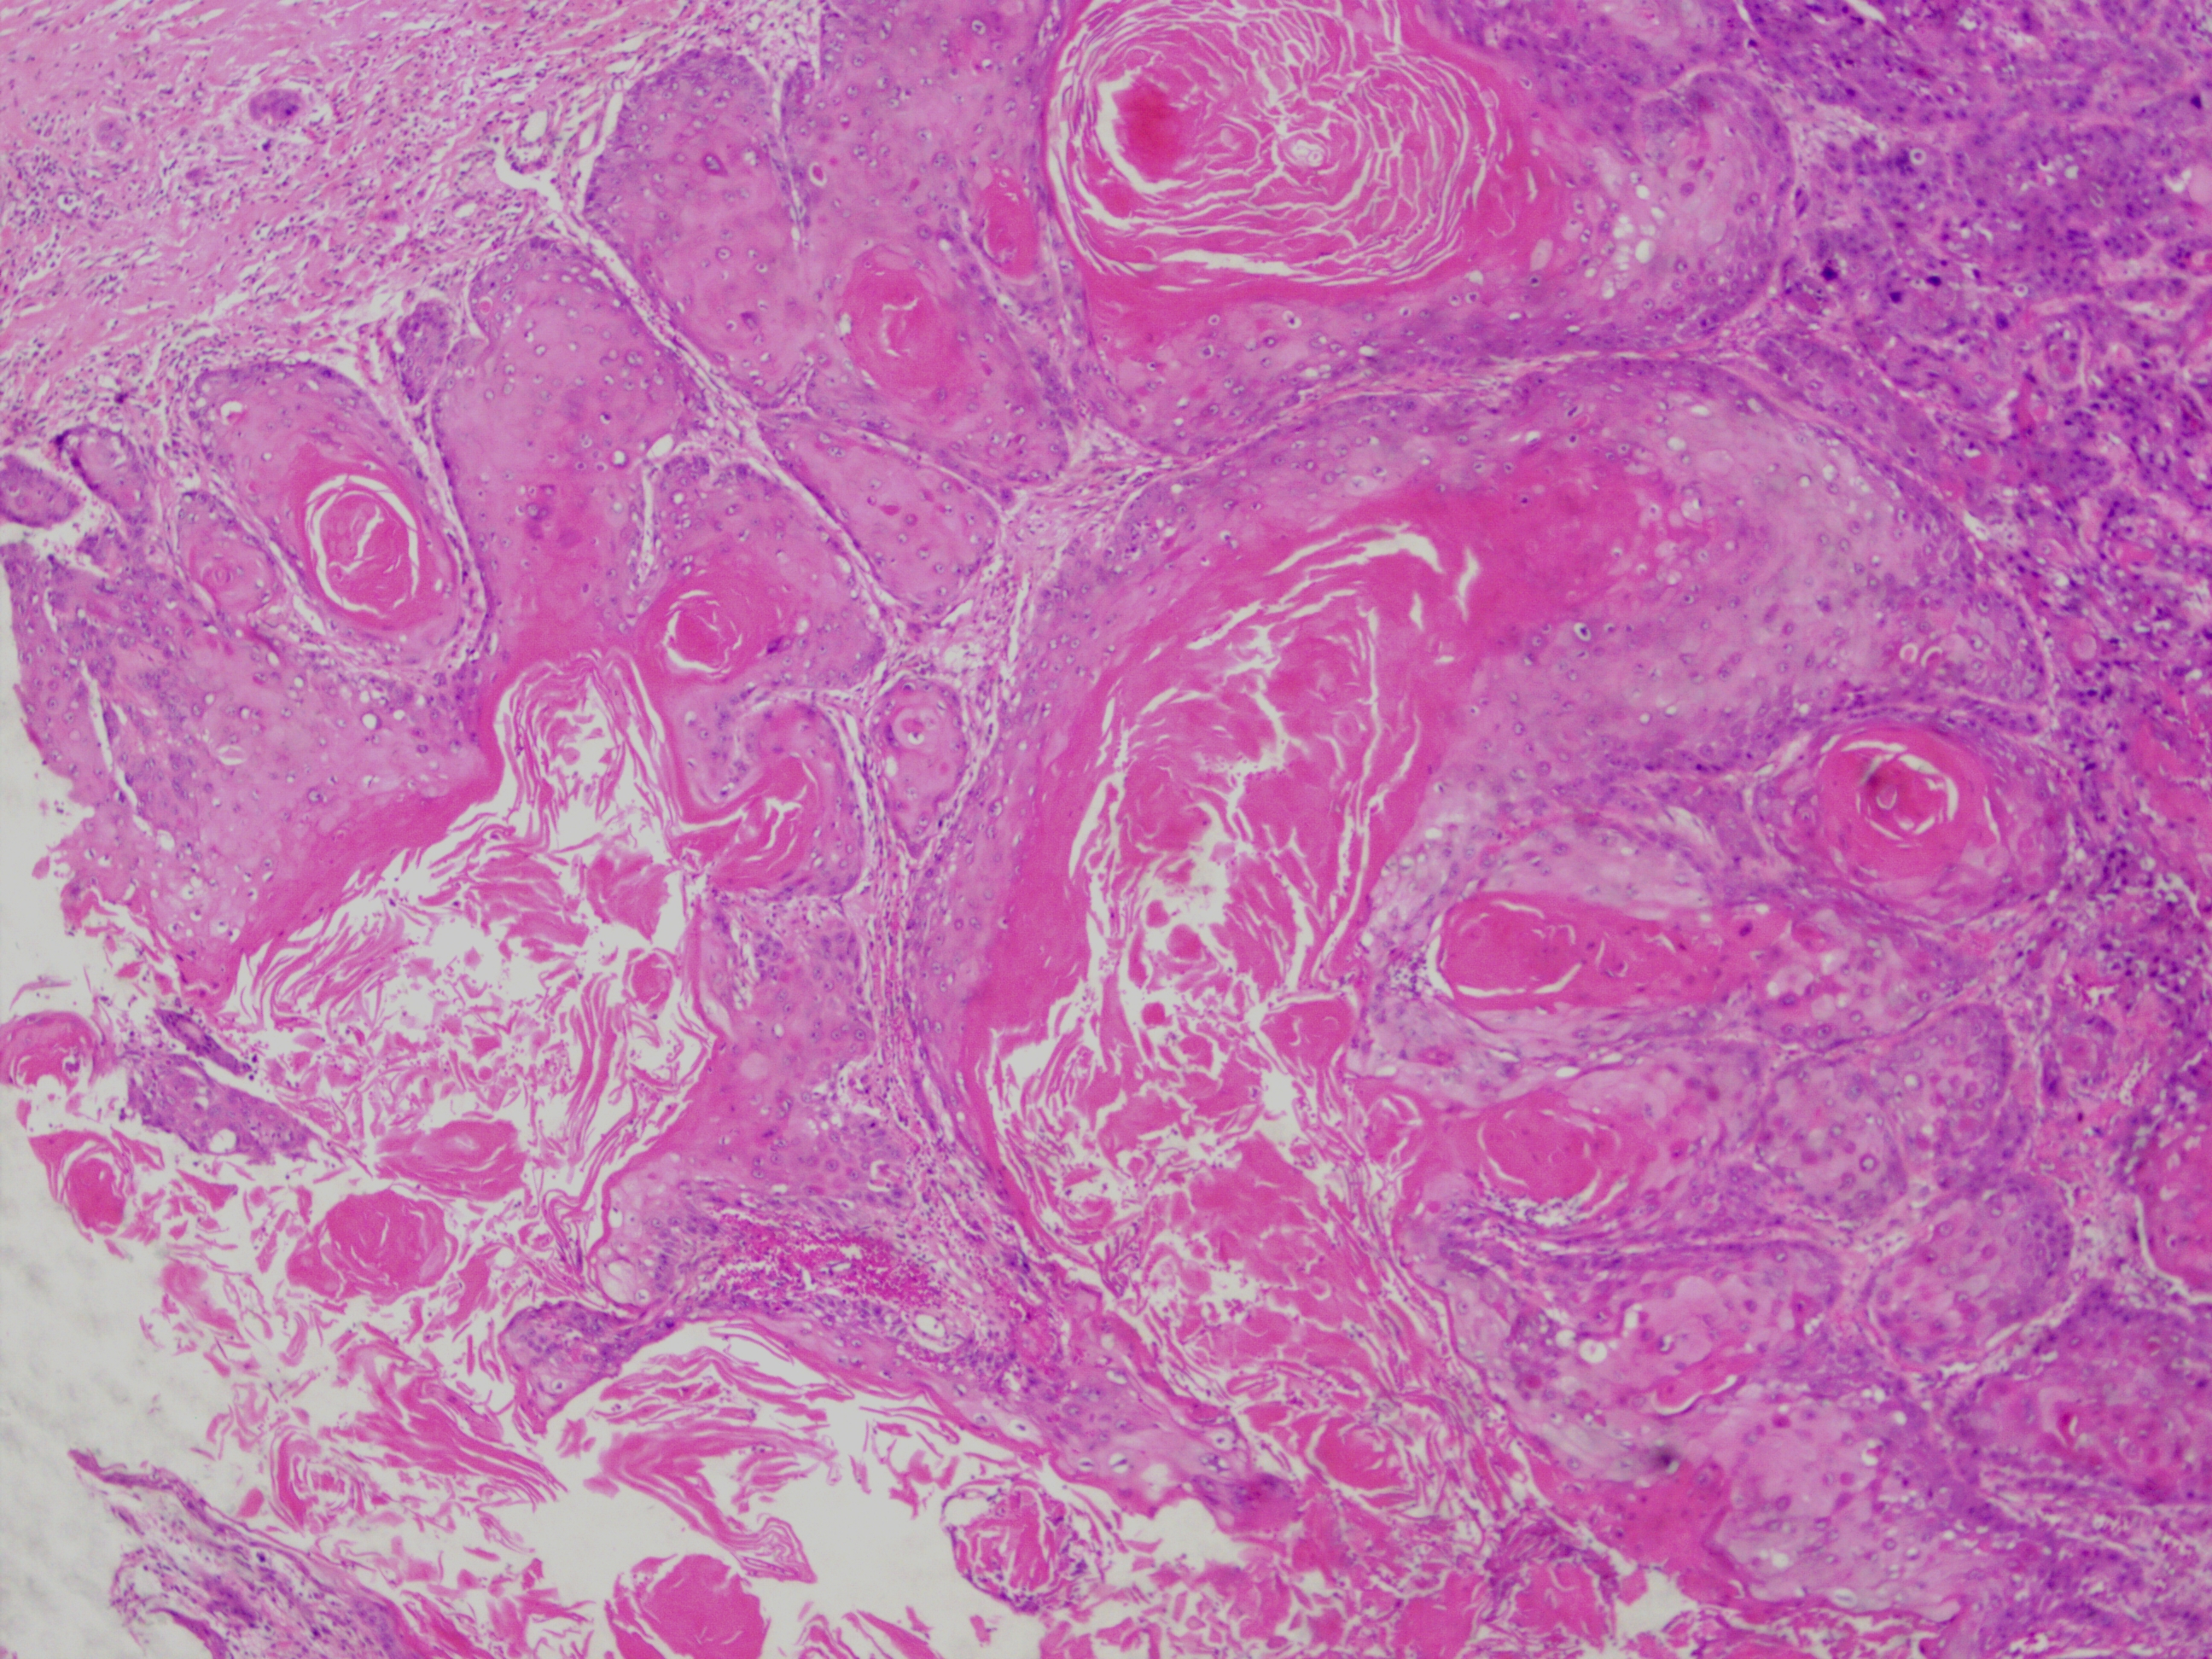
Figure 1. H&E, ×40.
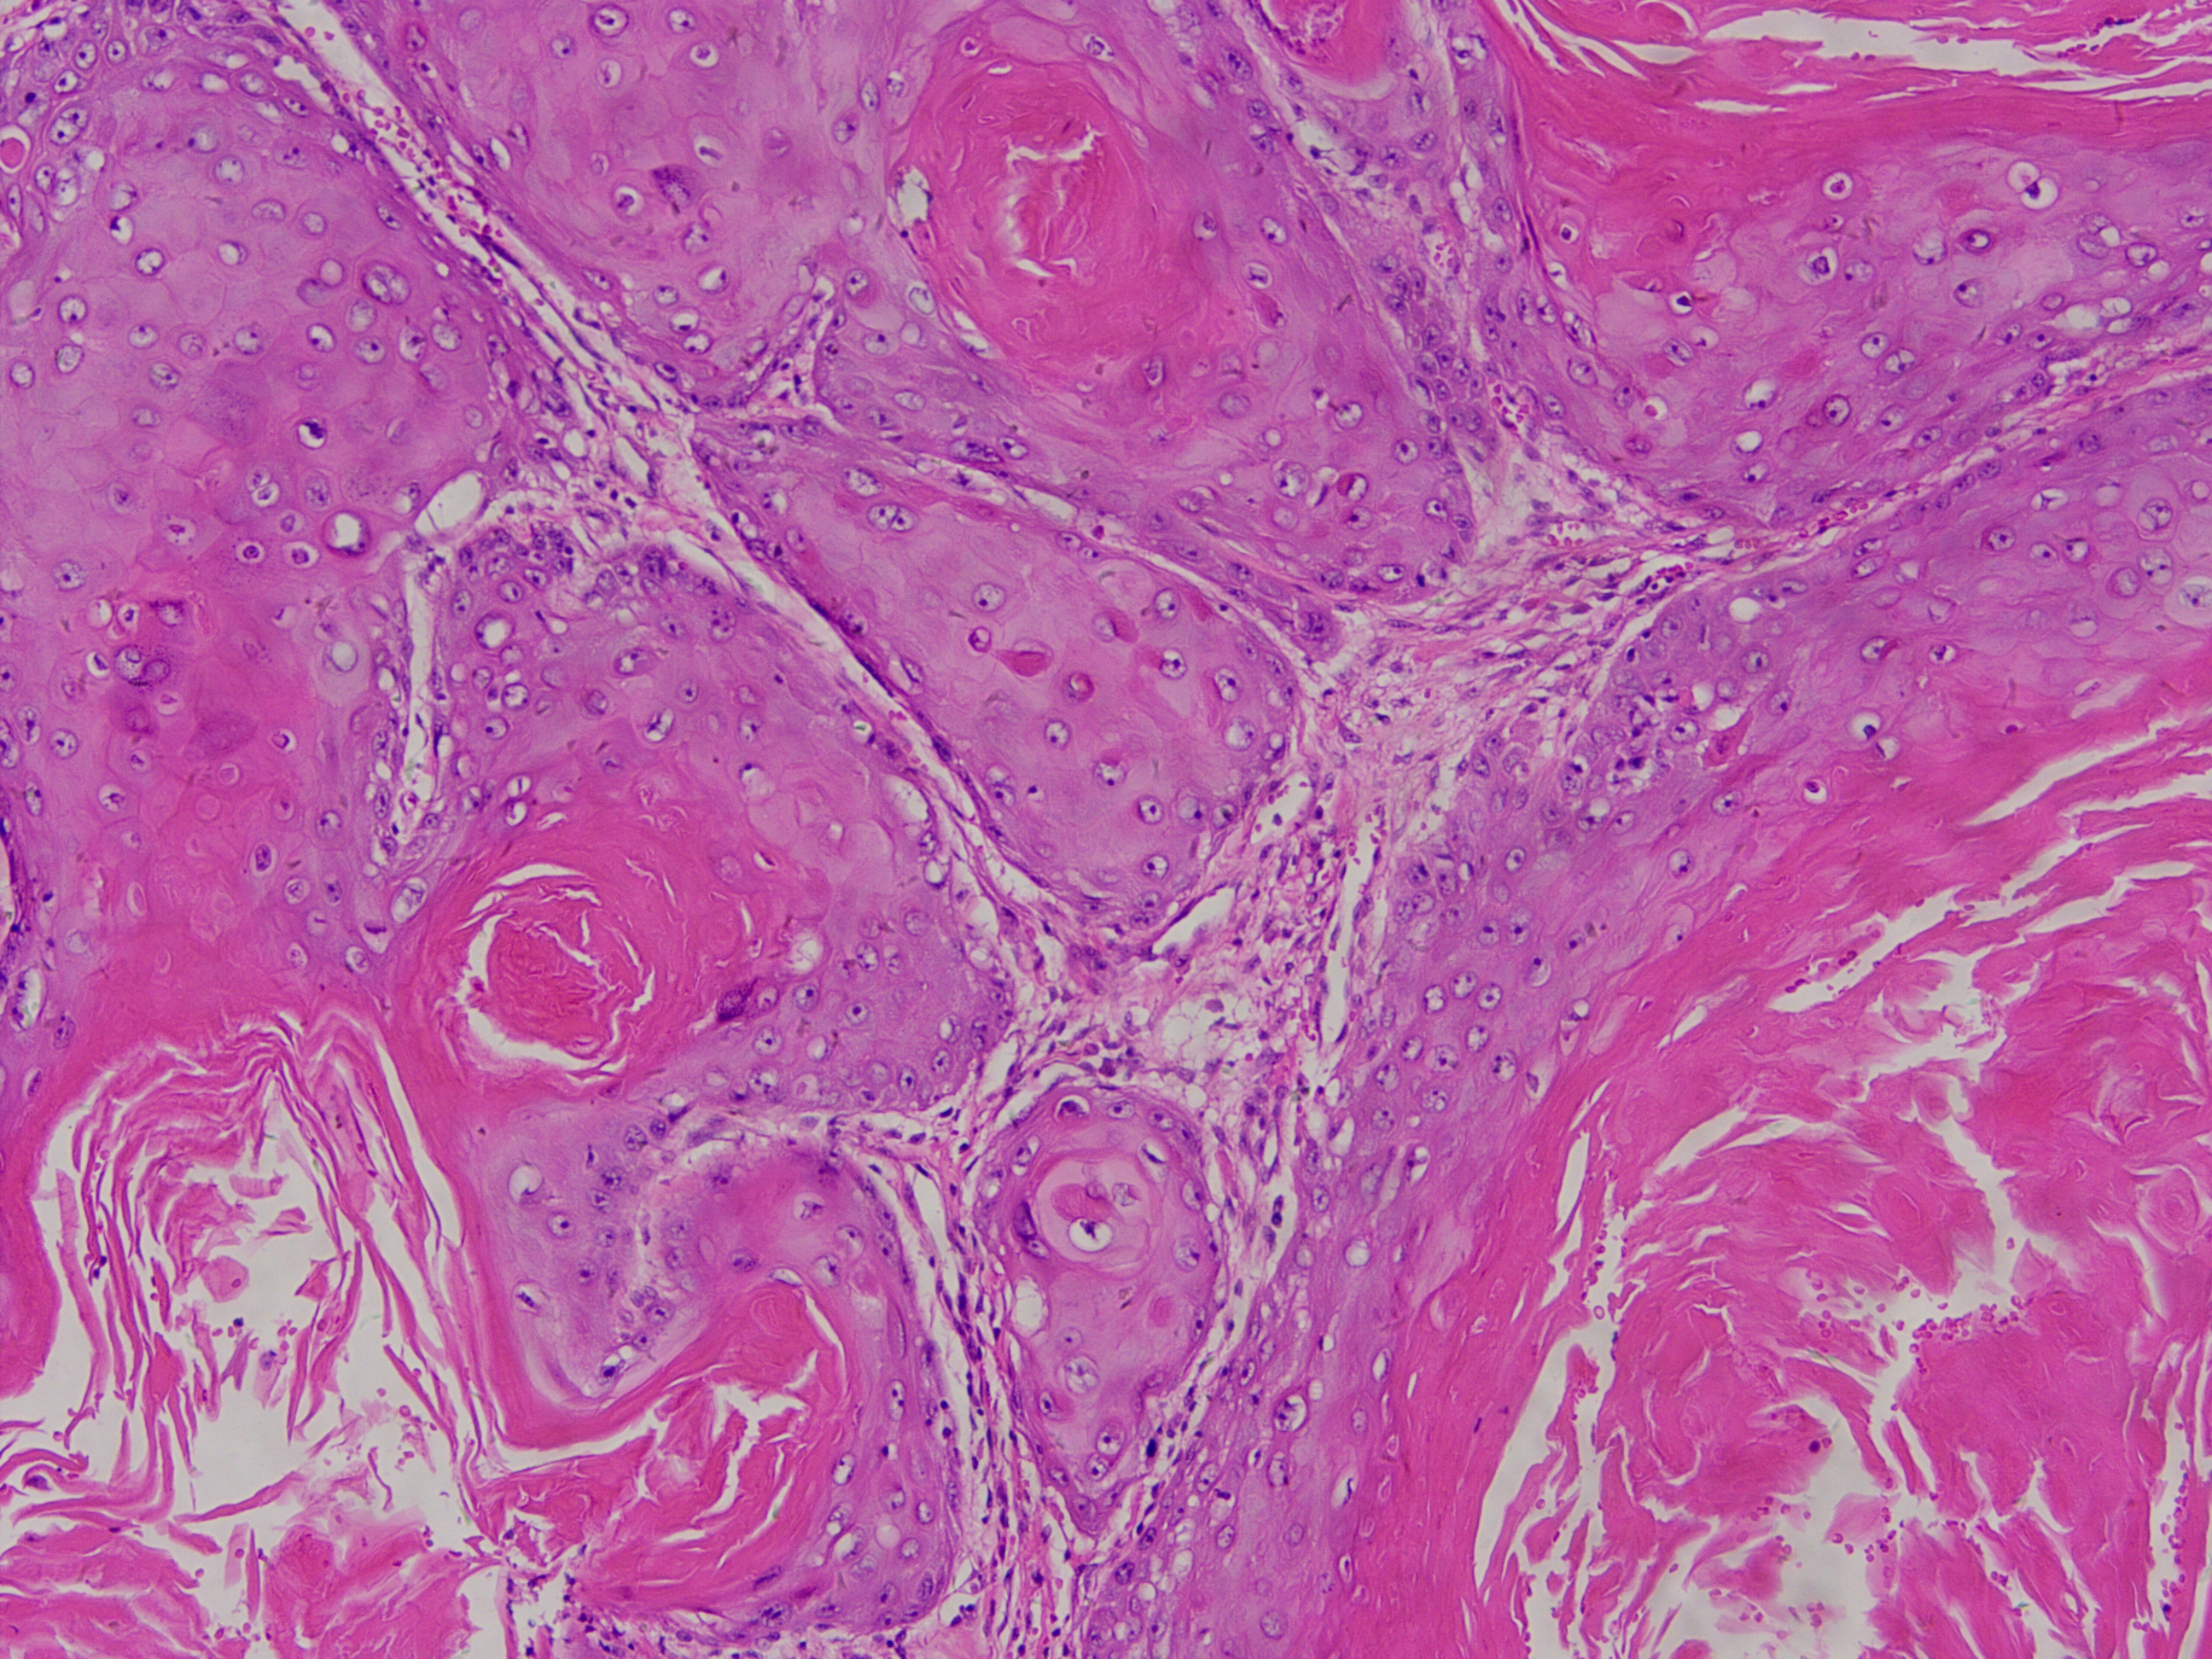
Figure 2. H&E, ×100.
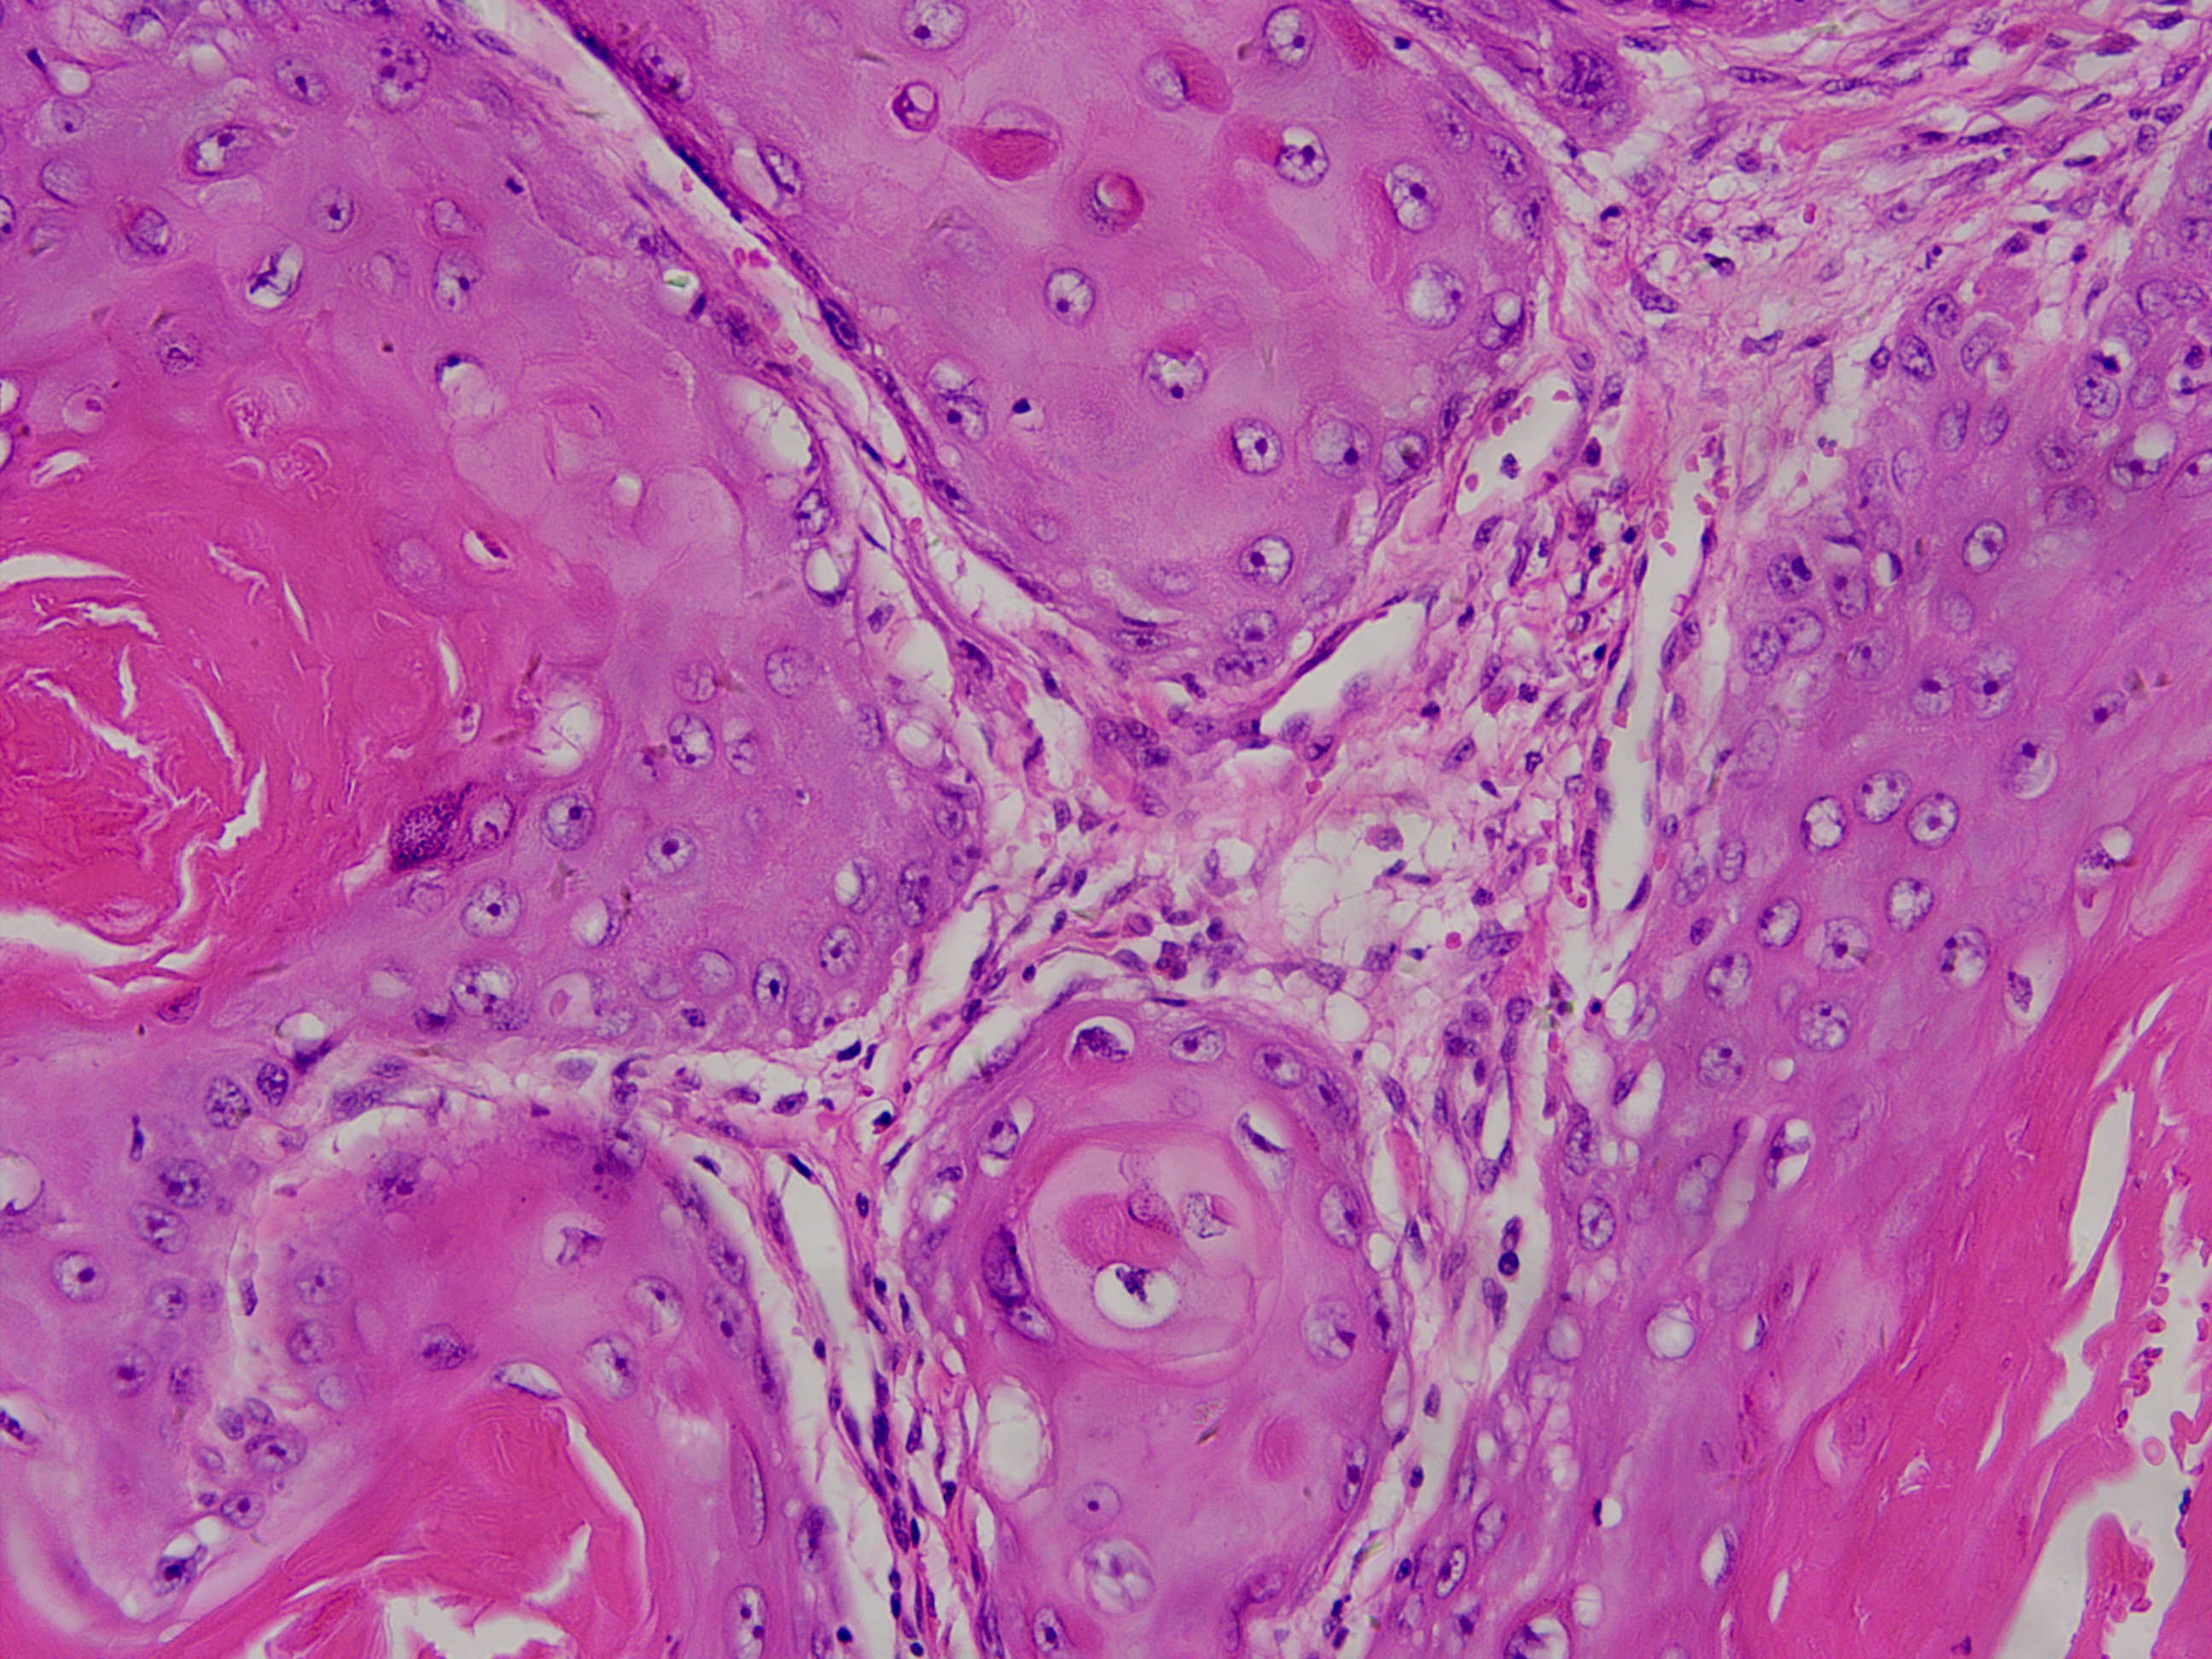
Figure 3. H&E, ×200.
Three microscope photos: a lesion removed from the oropharynx or palate, stained with H&E, showing the central part of the tumor.
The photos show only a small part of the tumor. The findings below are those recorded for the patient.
Diagnosis: squamous cell carcinoma
Tumor differentiation: well differentiated
Perineural invasion (PNI): not noted
Intravascular tumor emboli: not noted
Regional lymph node metastasis: noted
Surgical margin: negative